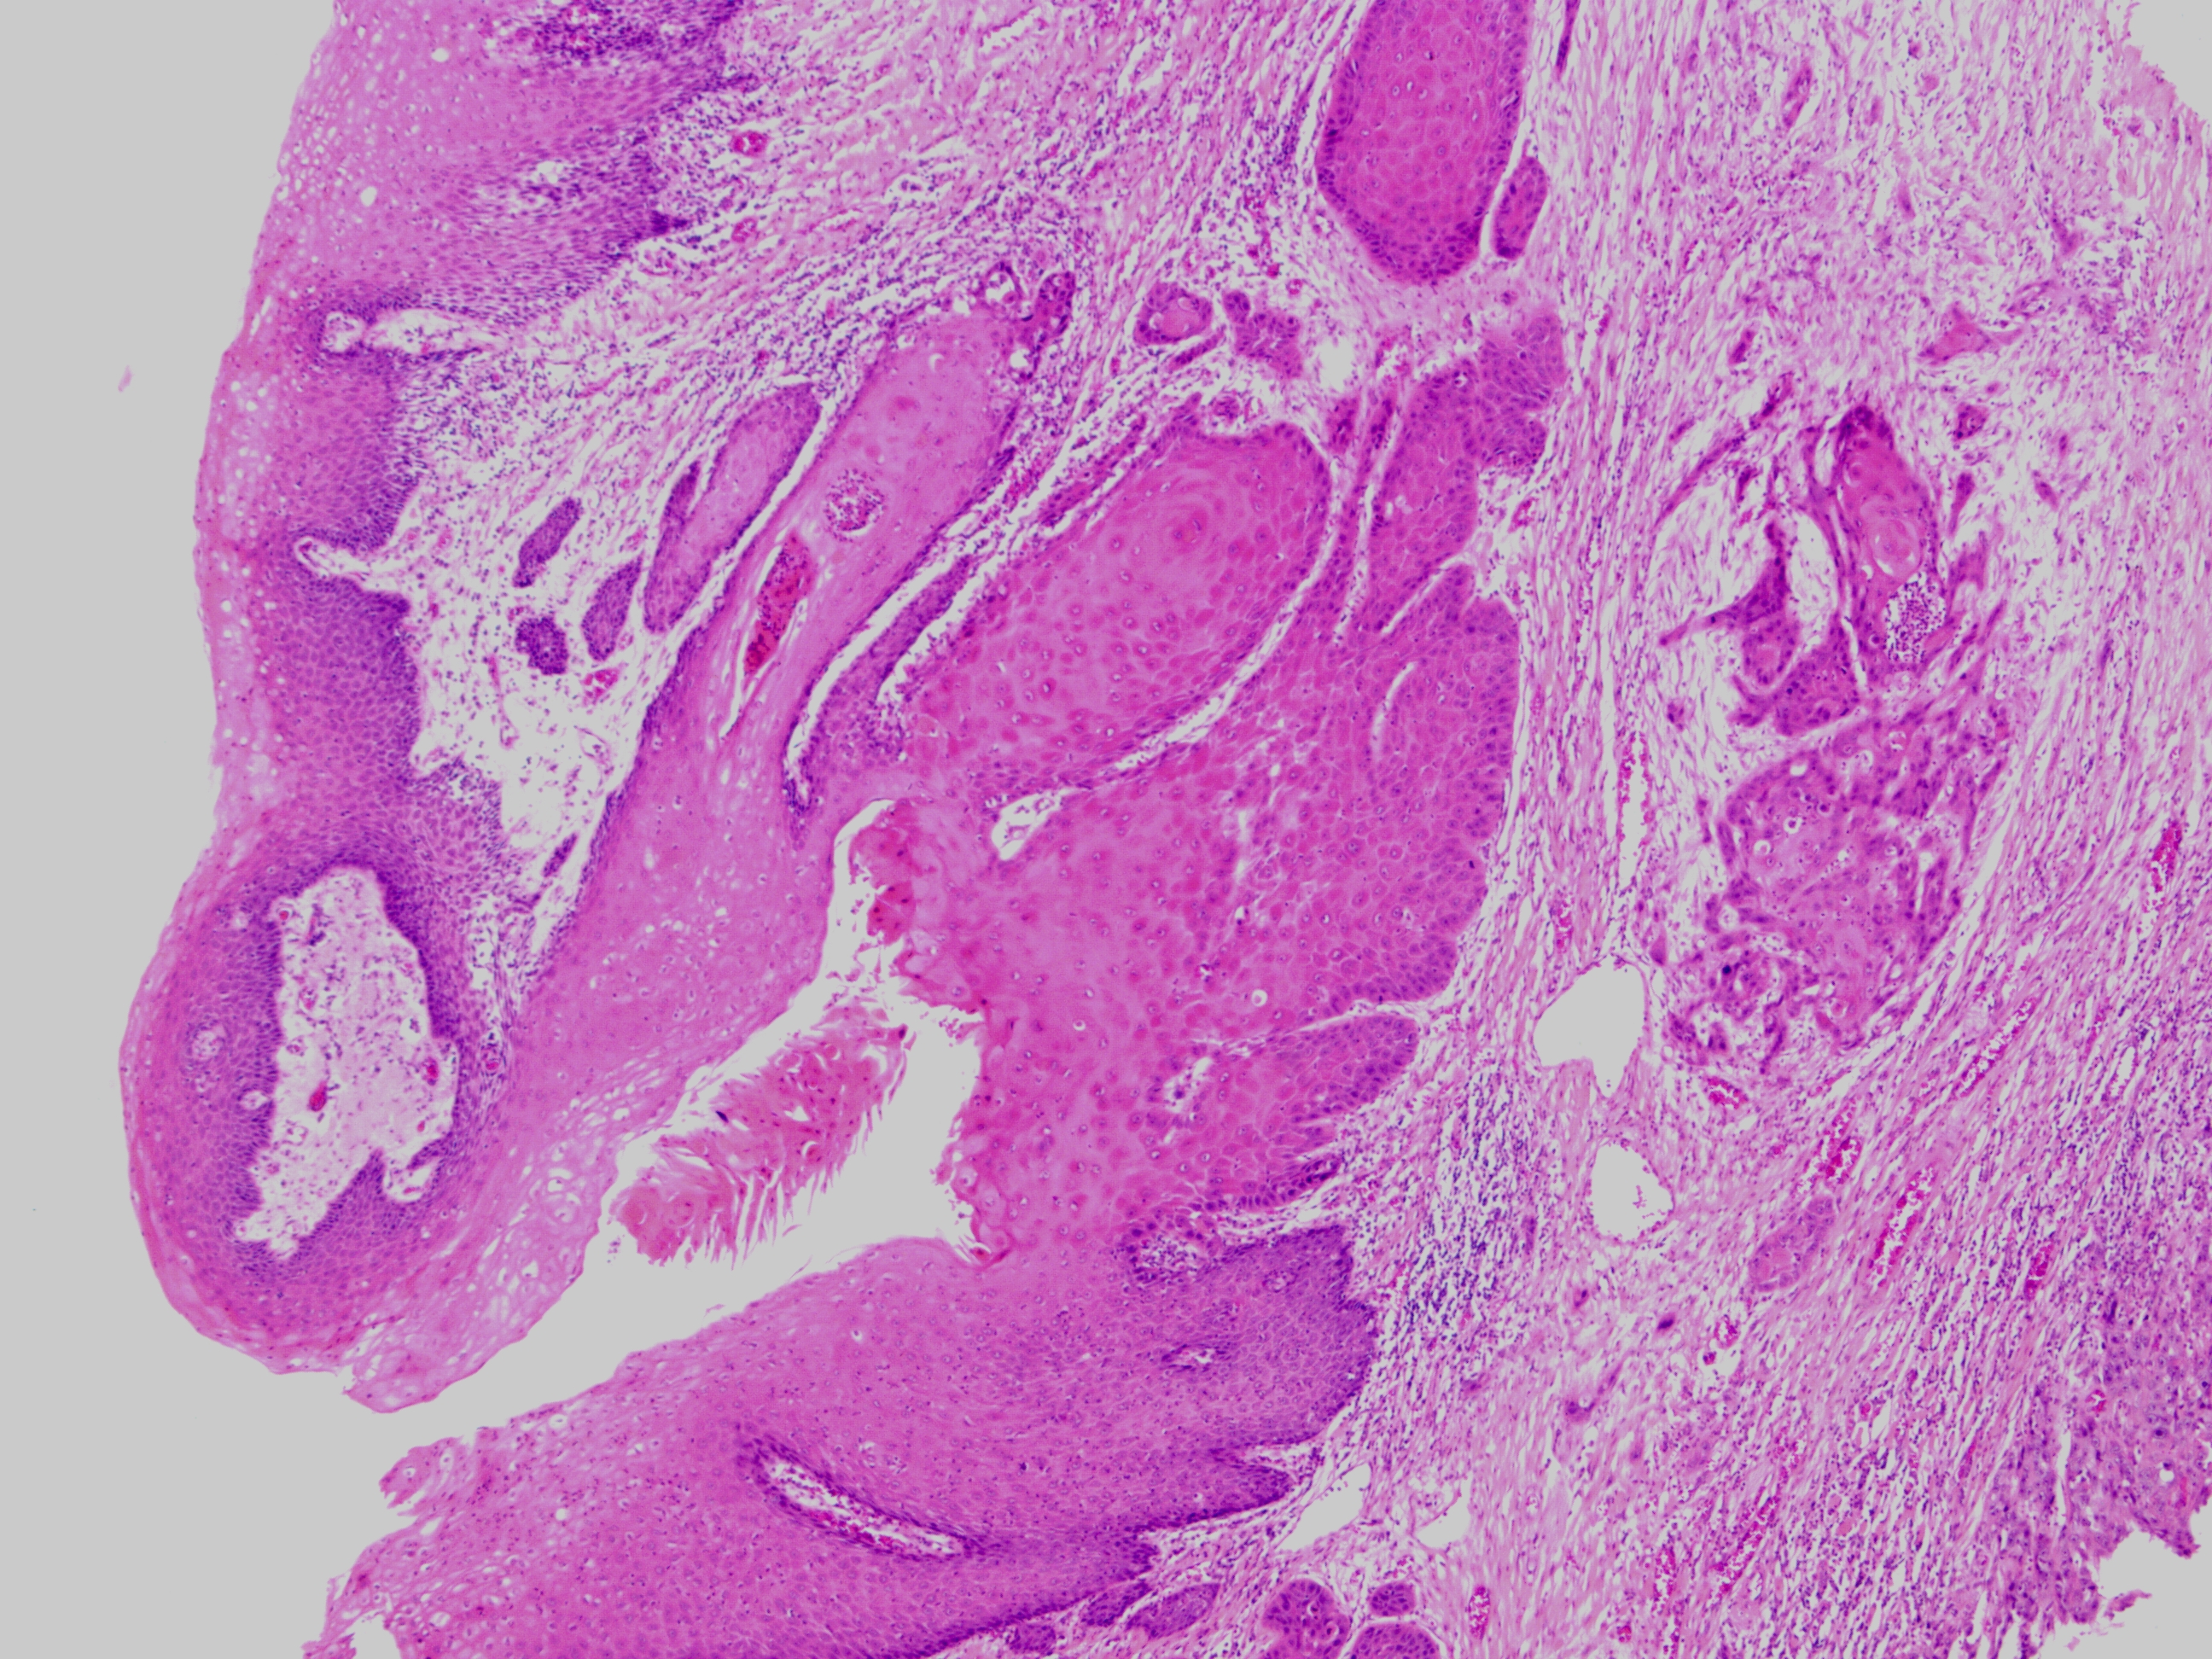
View 1: original magnification ×40.
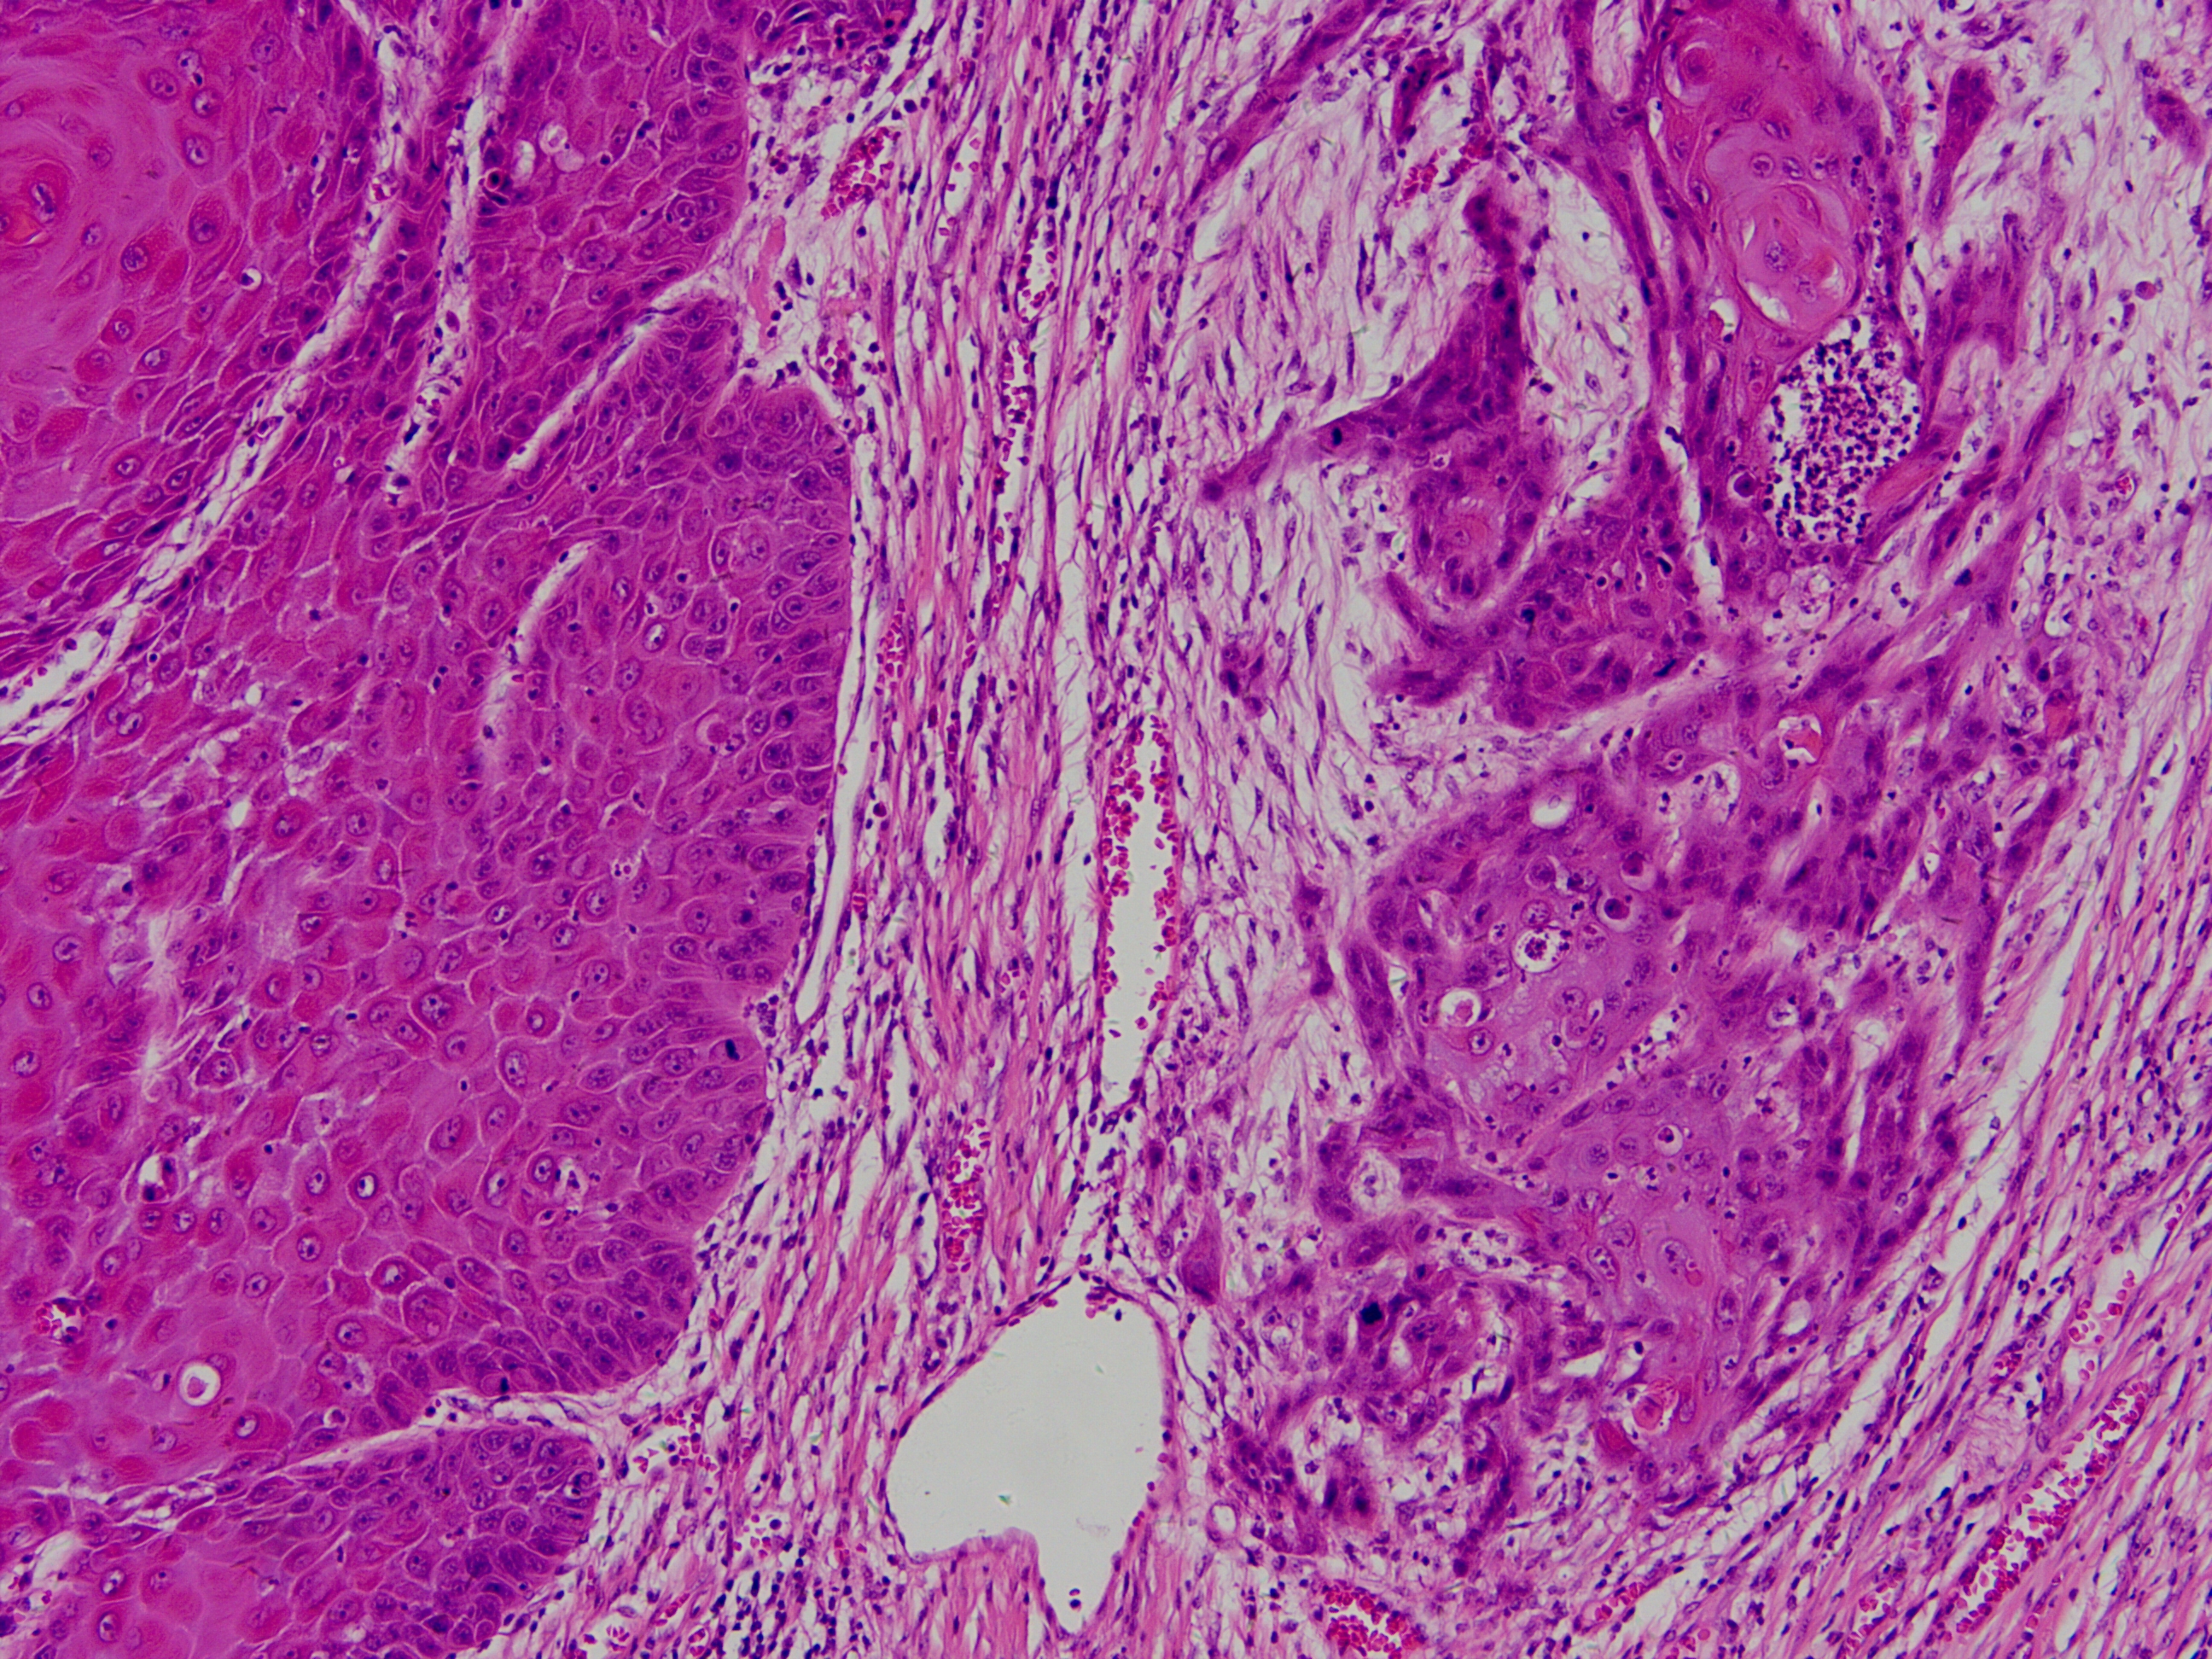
View 2: original magnification ×100.
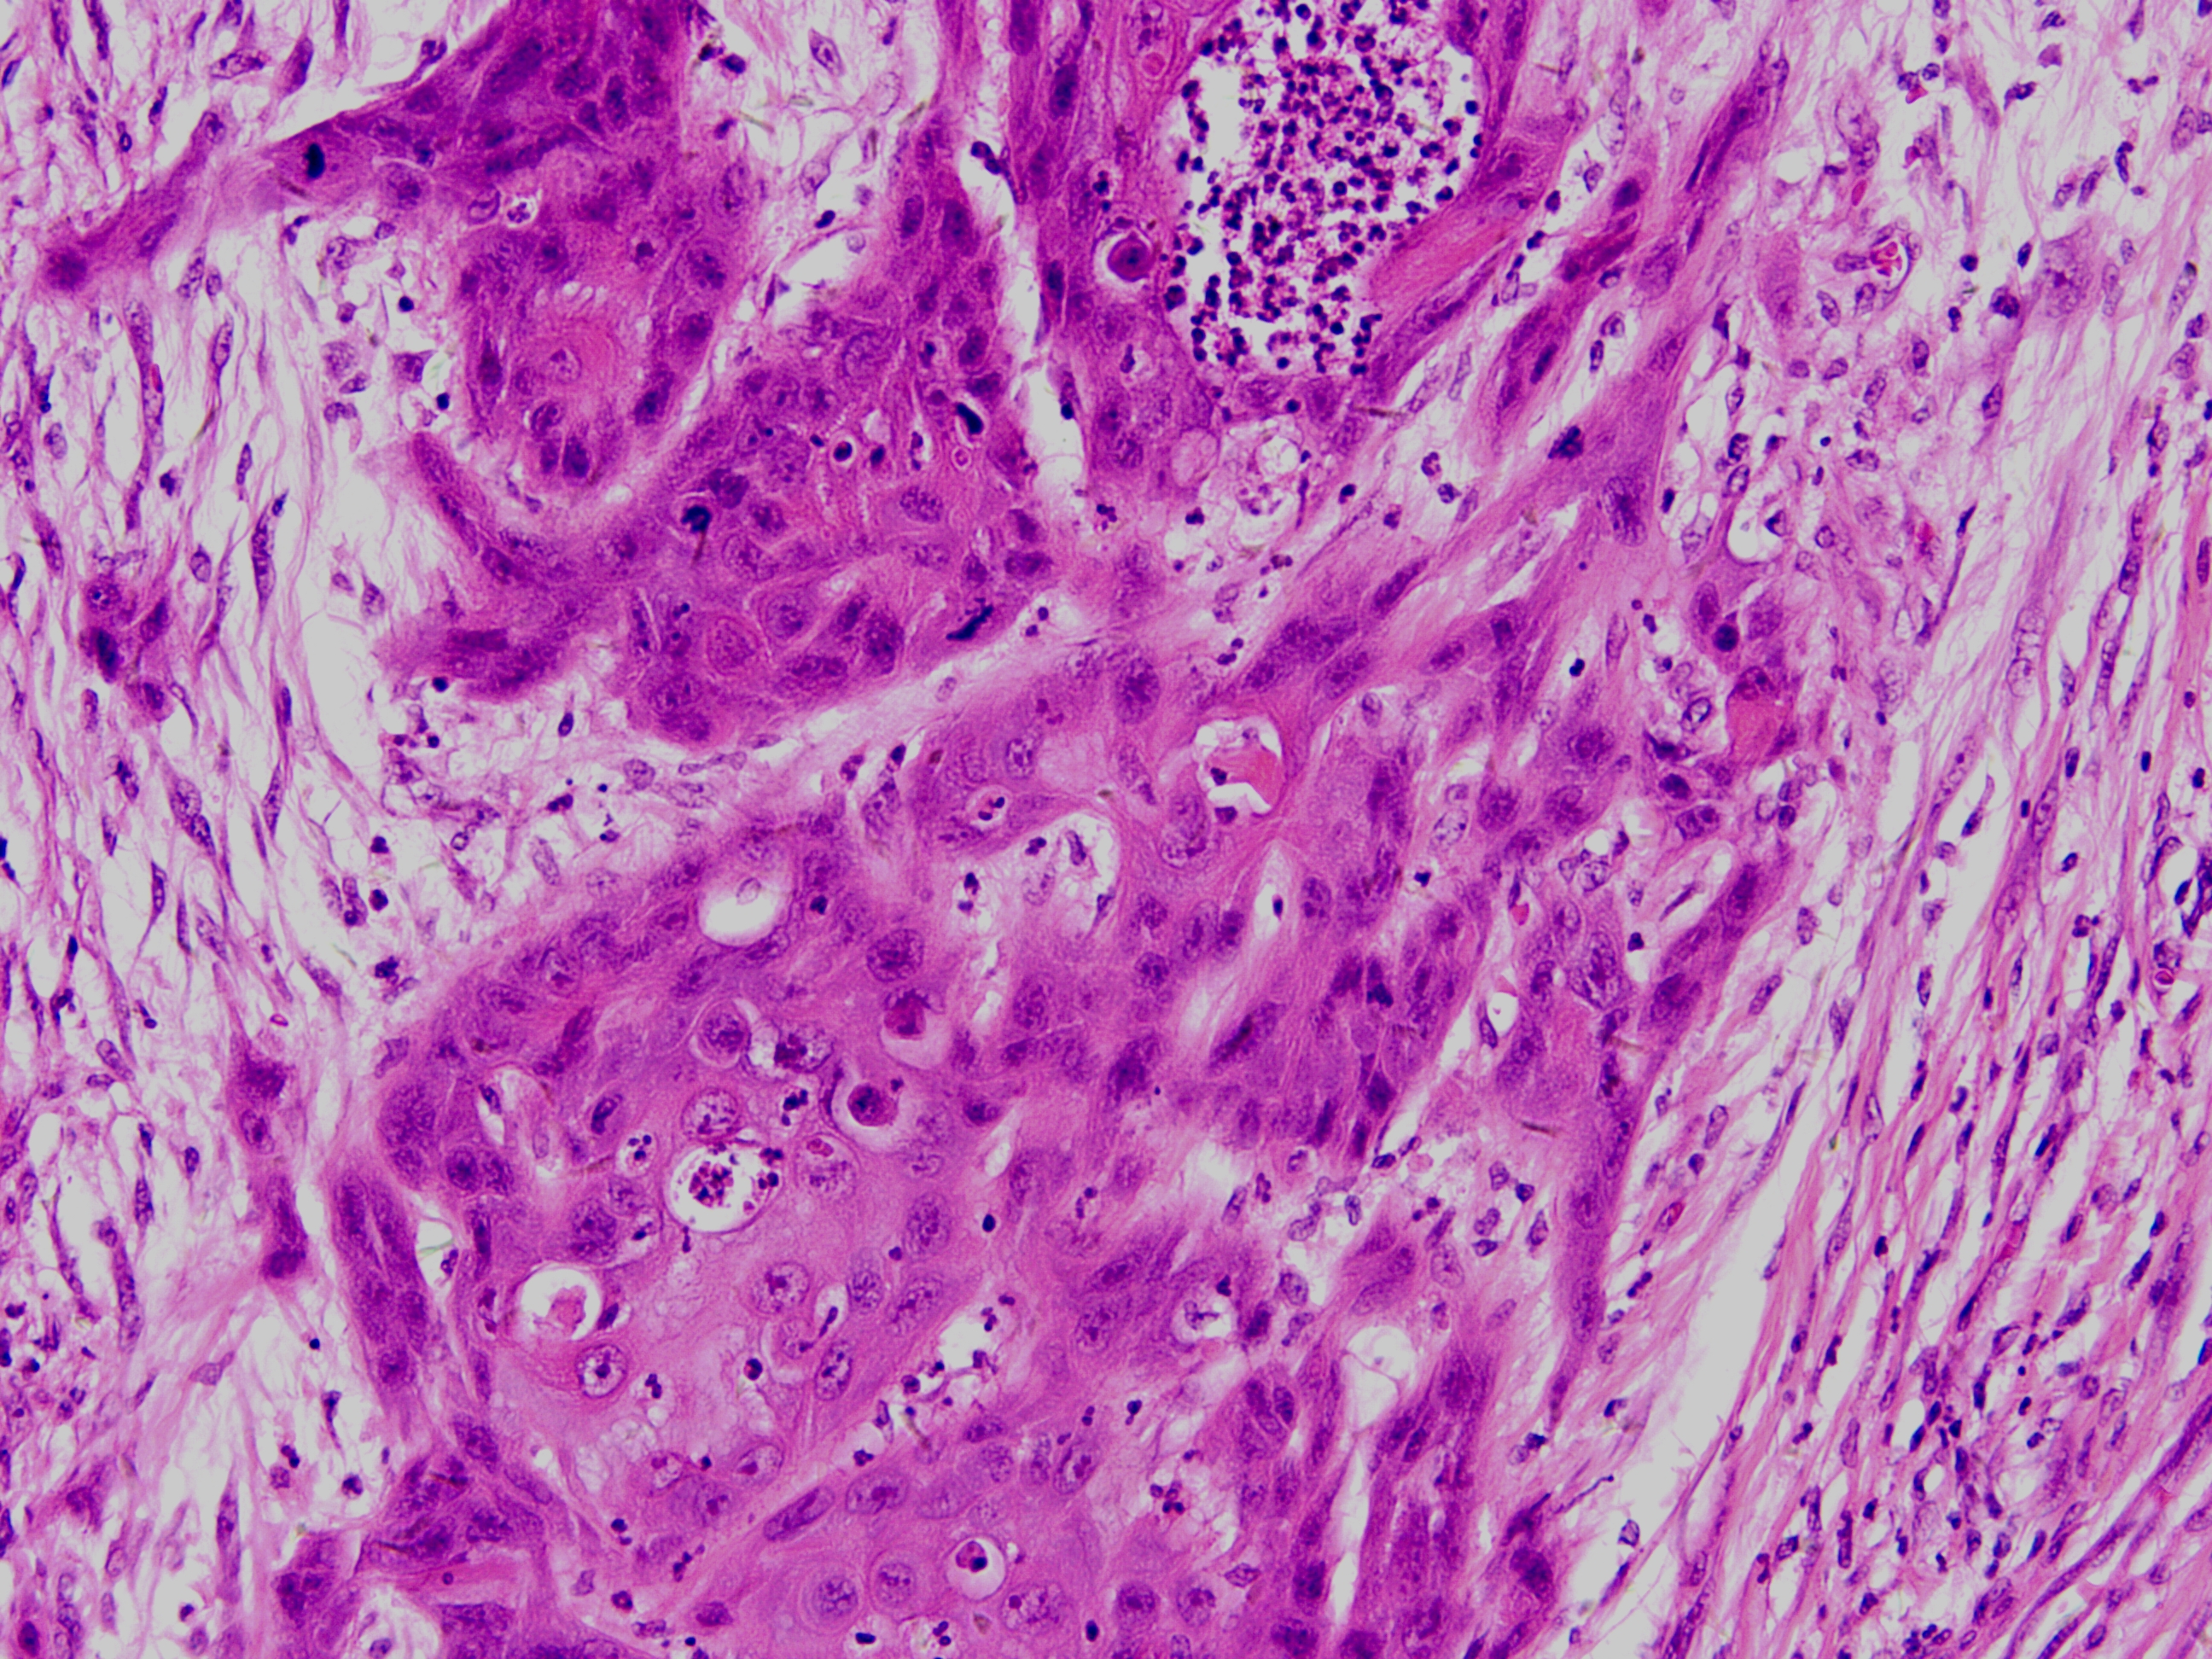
View 3: original magnification ×200.
Paraffin section from the gingiva or jaw, H&E: three views of one area from the tumor.
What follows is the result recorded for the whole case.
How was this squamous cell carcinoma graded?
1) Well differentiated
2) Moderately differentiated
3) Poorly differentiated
Answer: 2) Moderately differentiated.